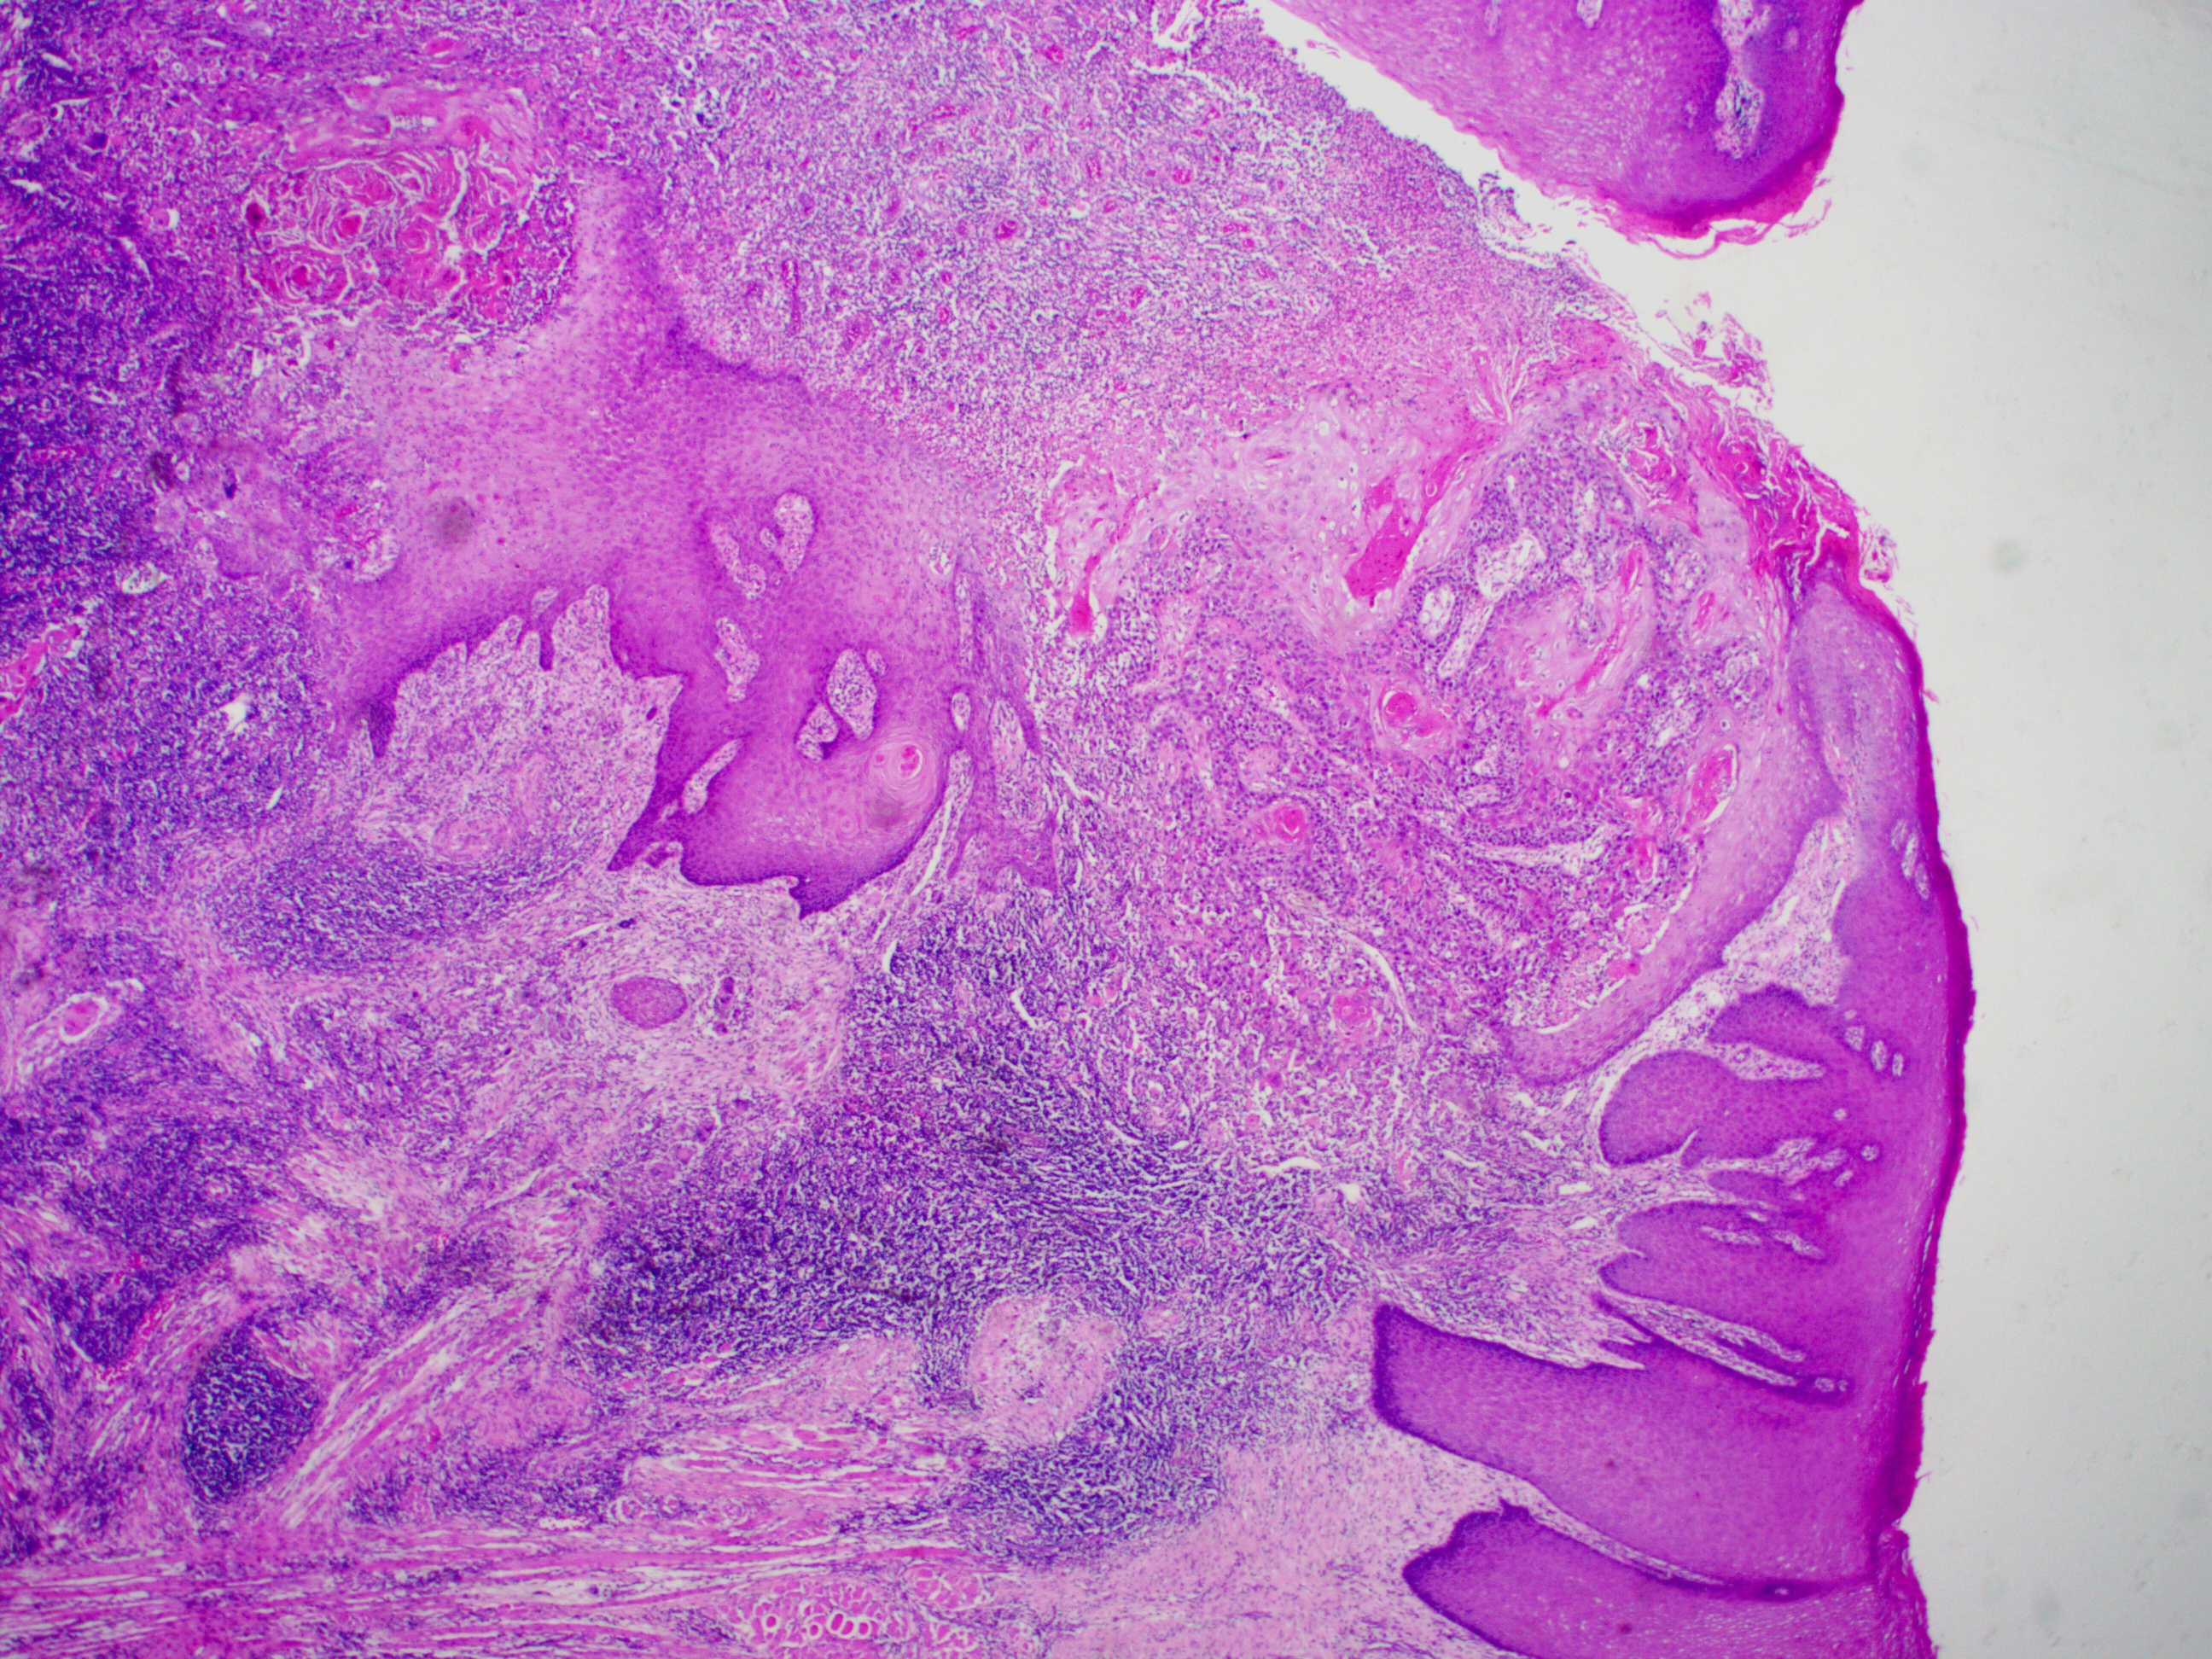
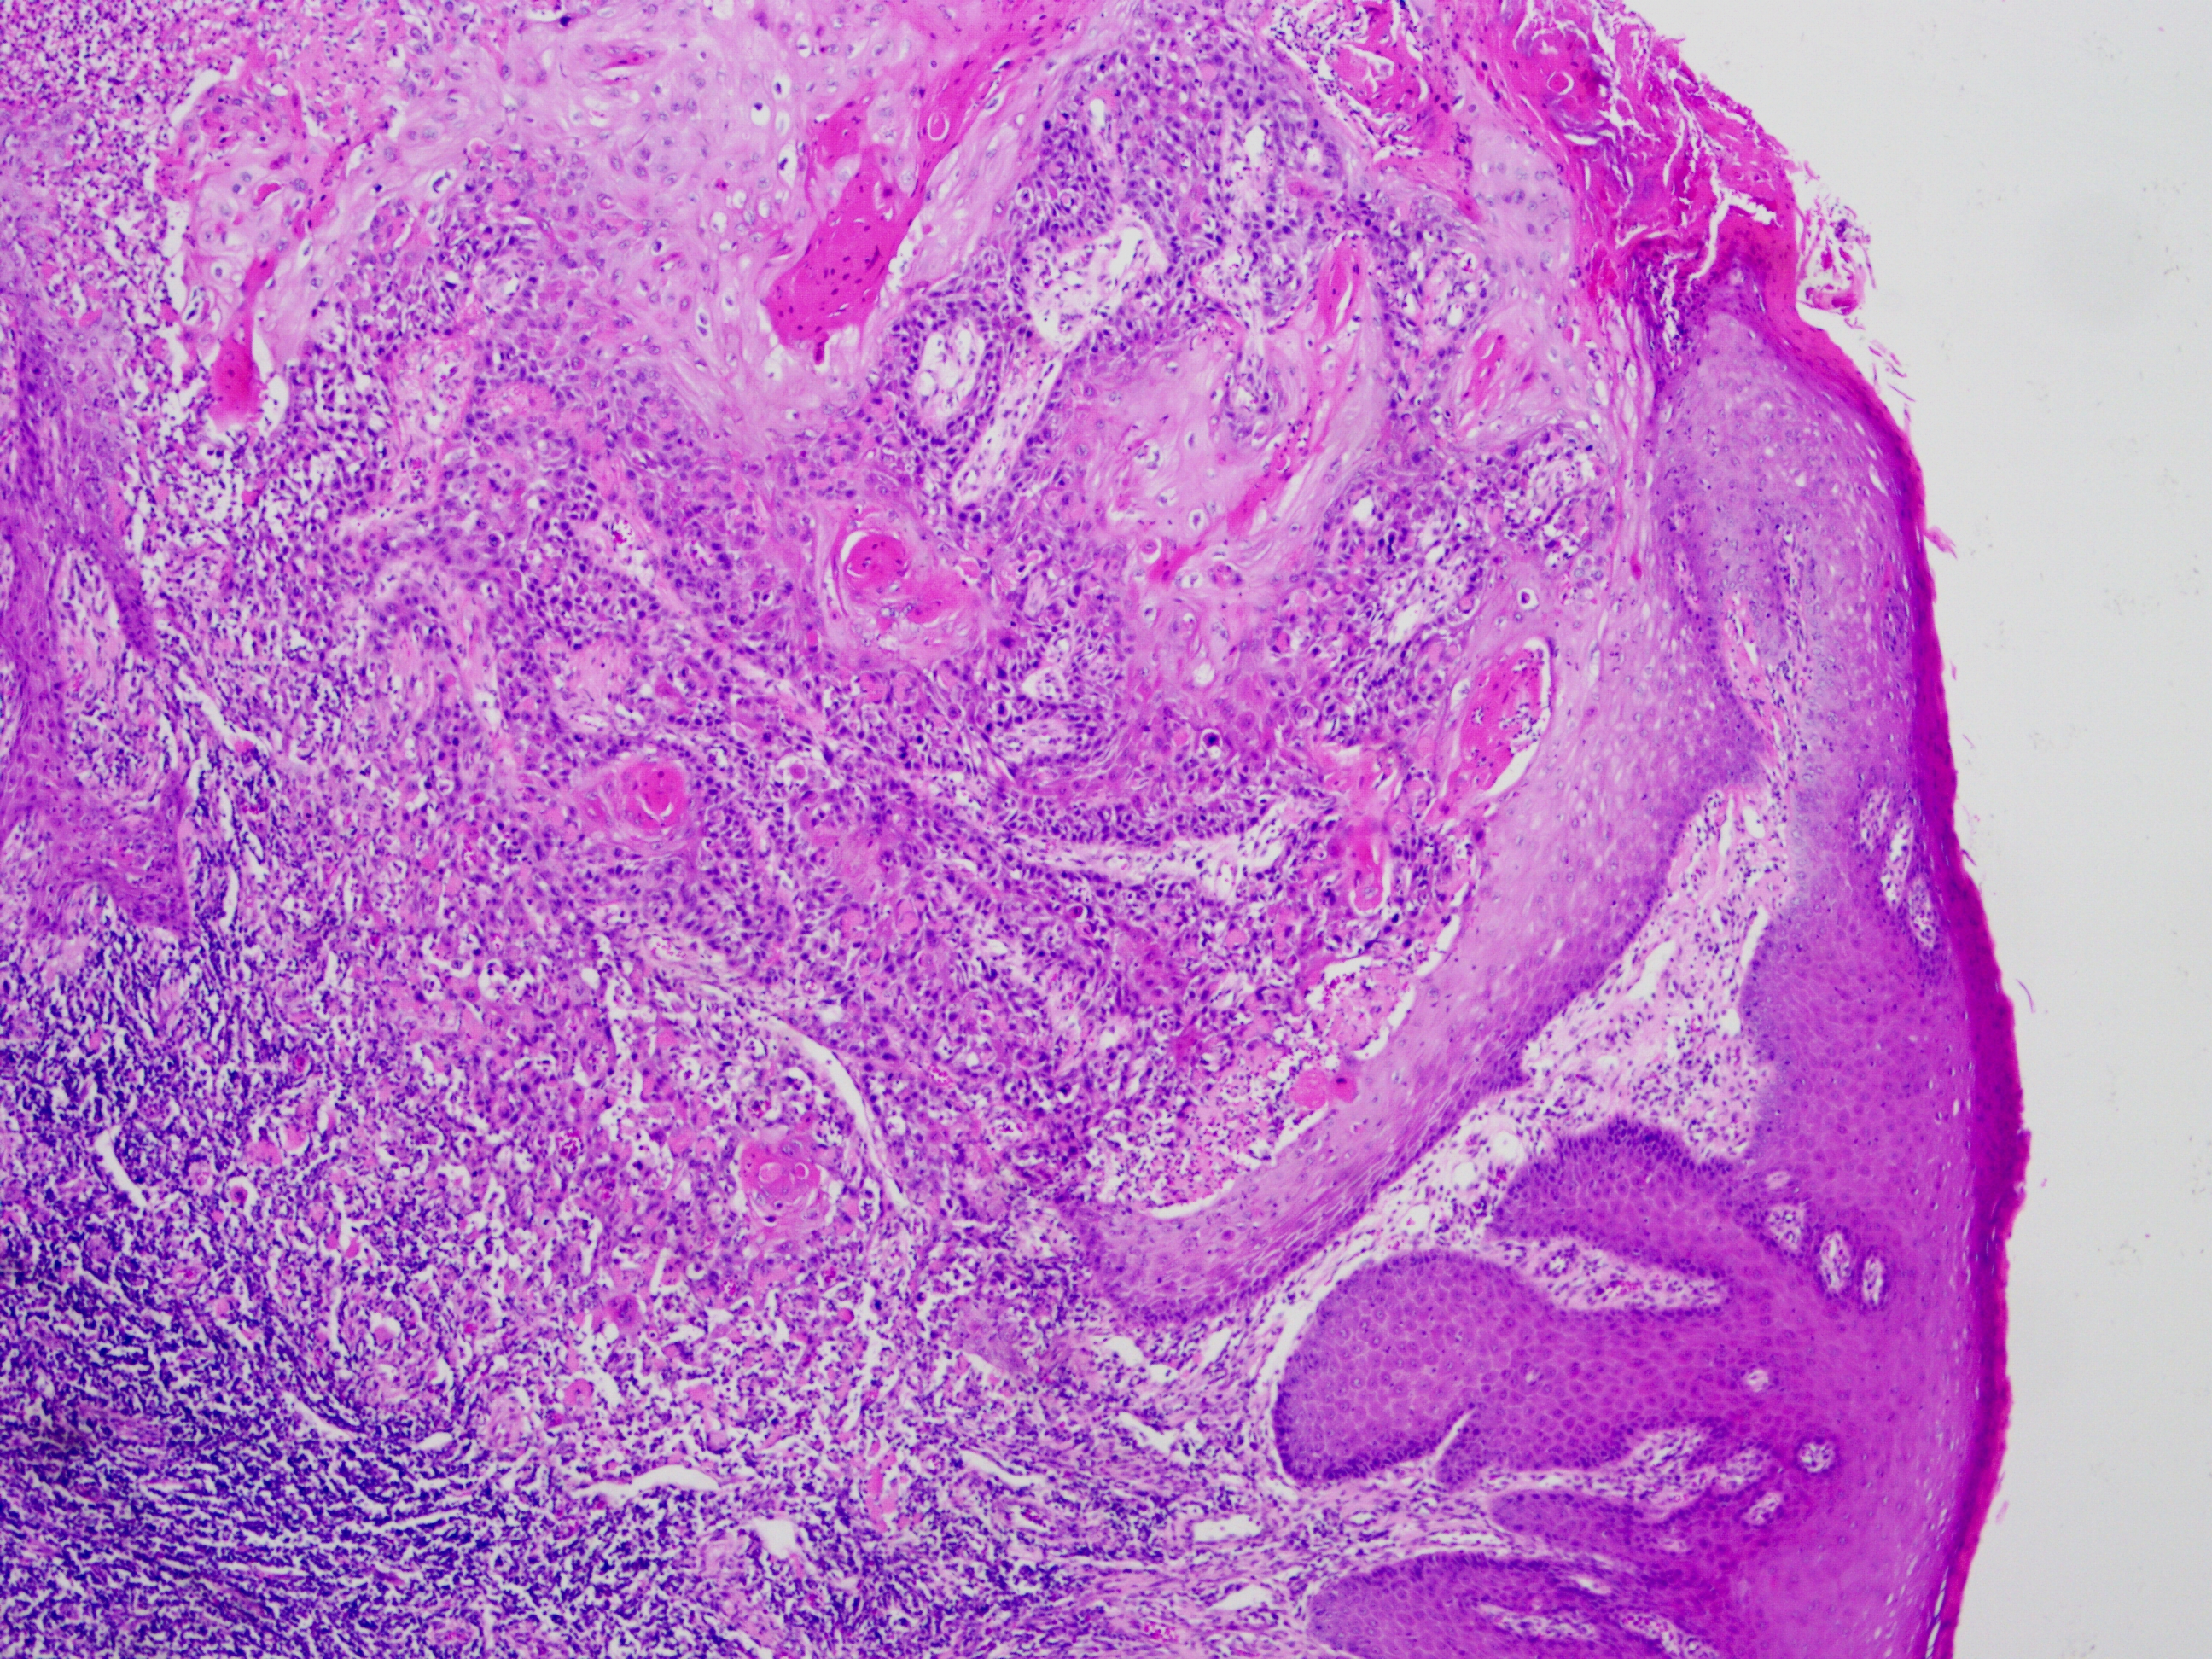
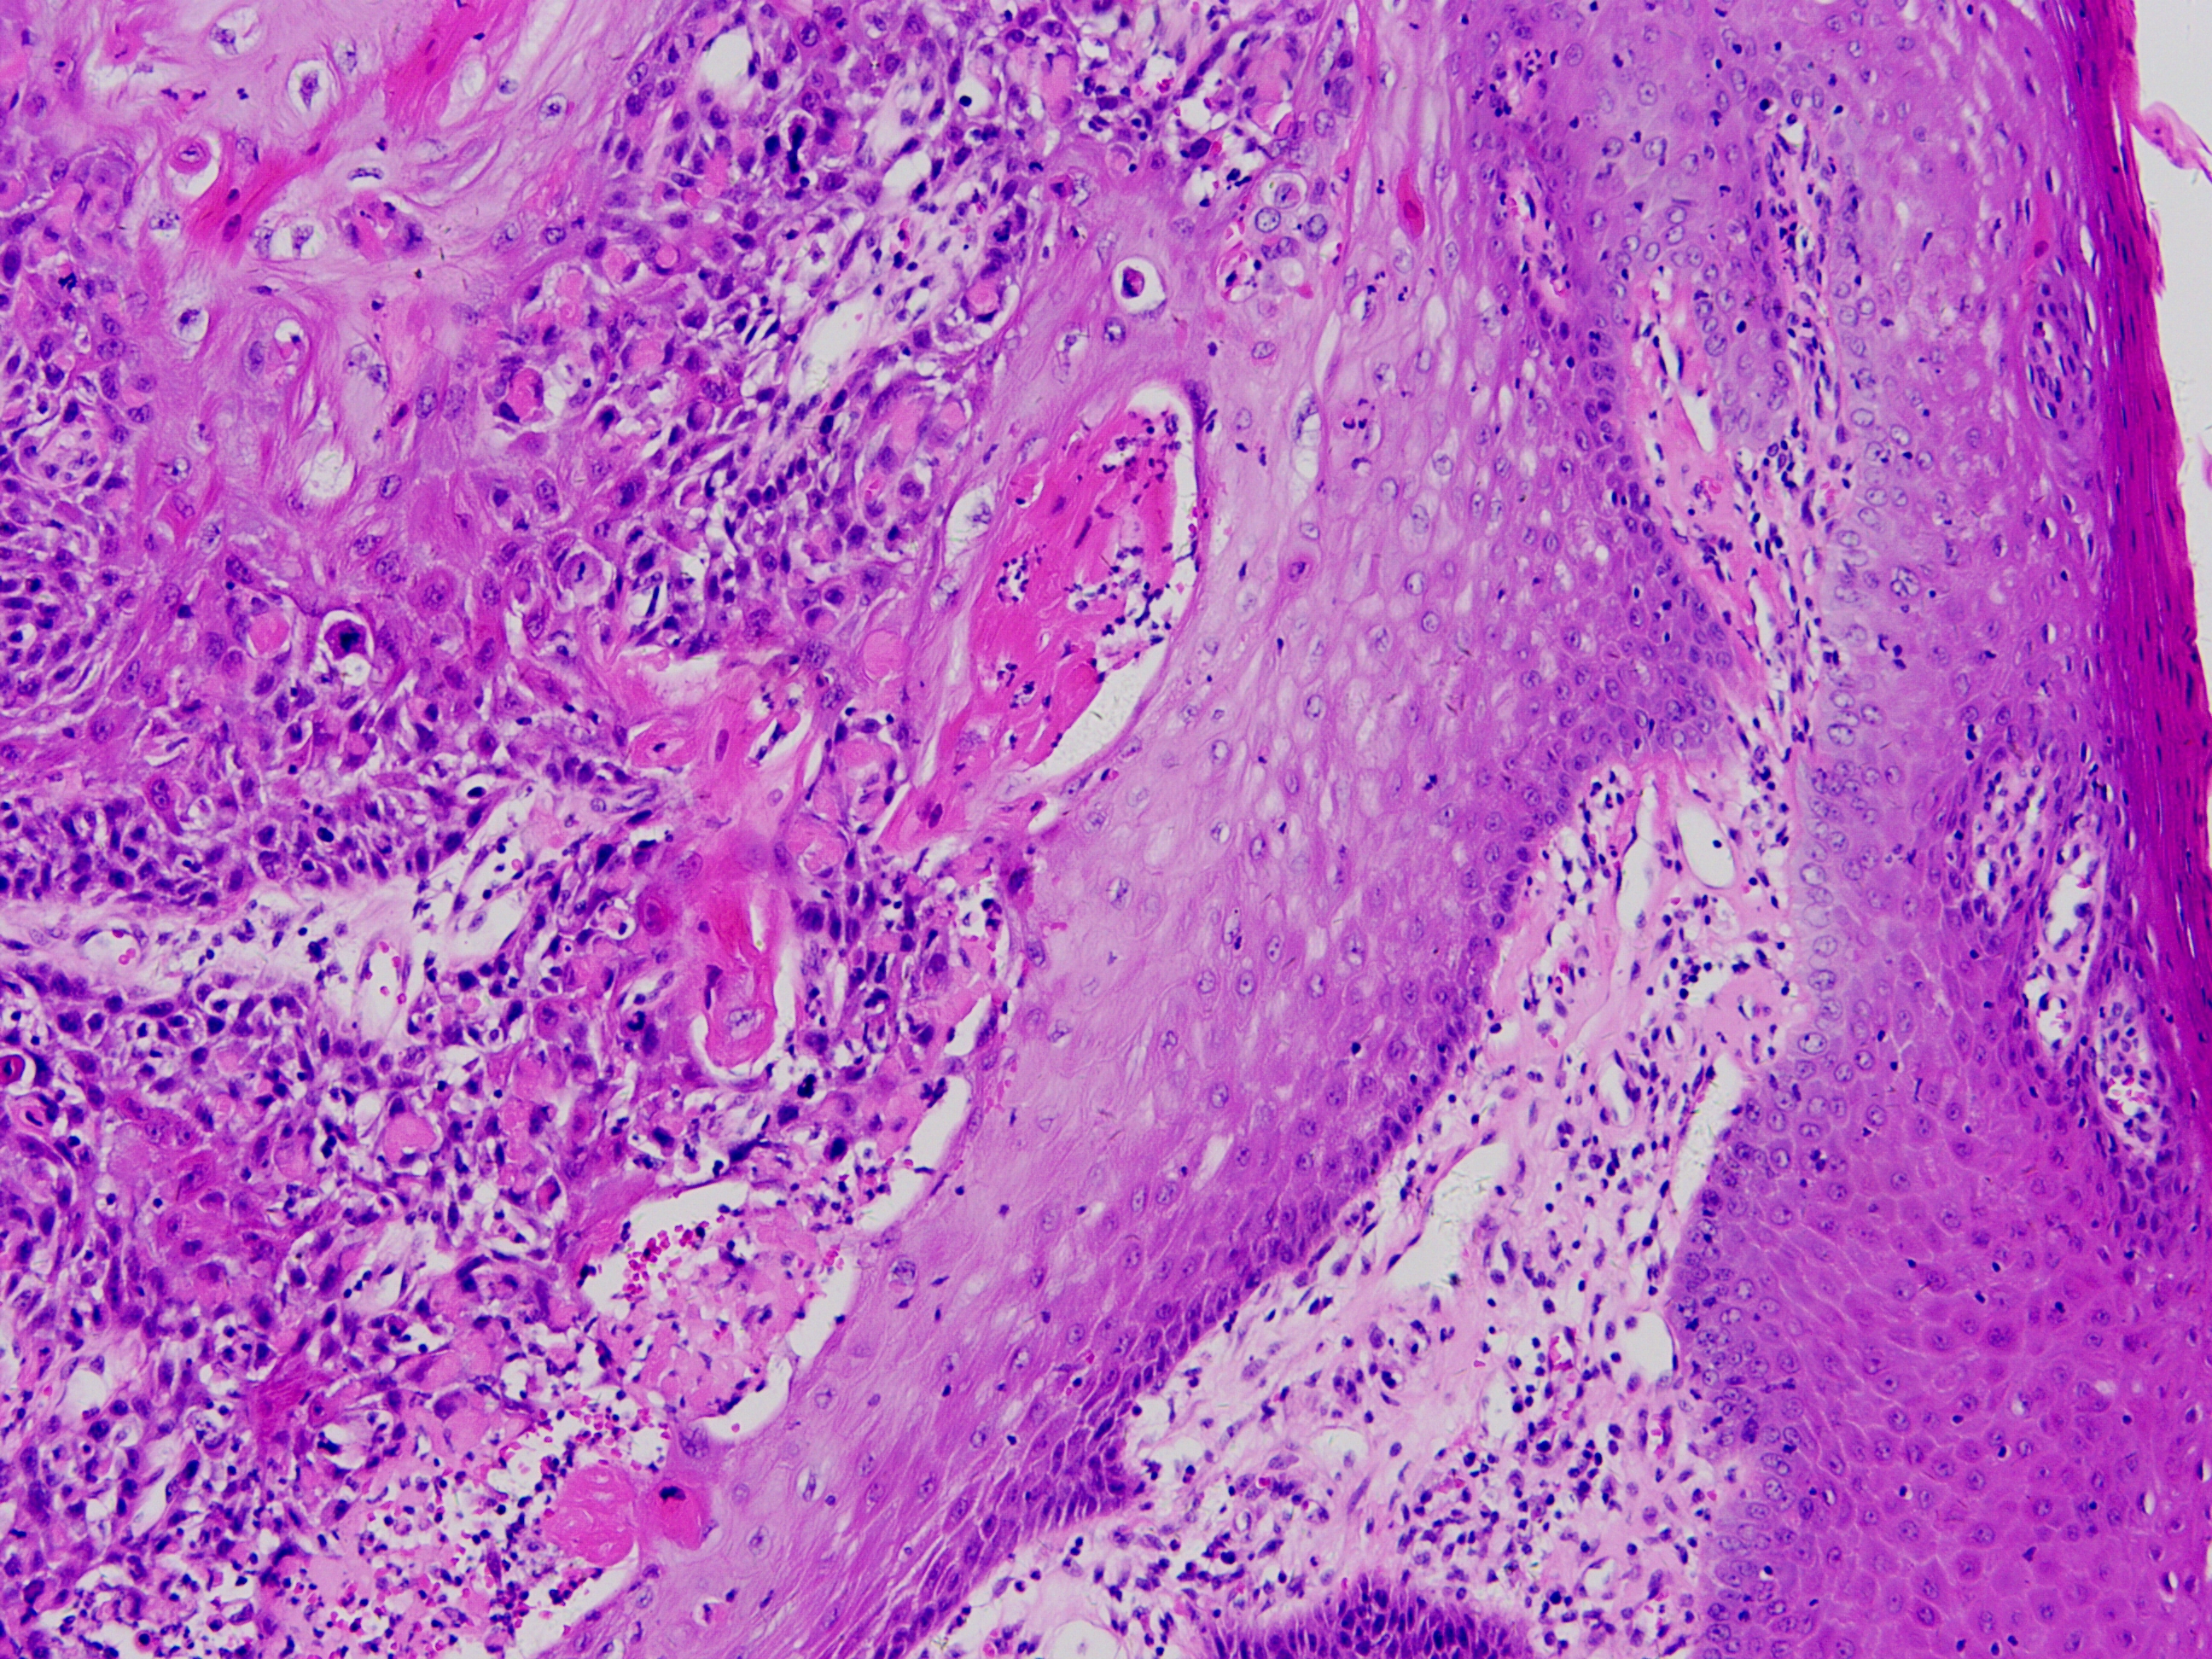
Paraffin section from the tongue, H&E: three microscope photos from the tumor at total magnifications of 20×, 40× and 100×, in that order.
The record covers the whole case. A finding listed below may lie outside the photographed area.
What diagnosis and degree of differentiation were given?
Oral squamous cell carcinoma, moderately differentiated.
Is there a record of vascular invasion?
No.
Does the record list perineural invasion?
No, none was recorded.
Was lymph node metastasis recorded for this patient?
No.
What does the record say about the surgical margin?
Negative.